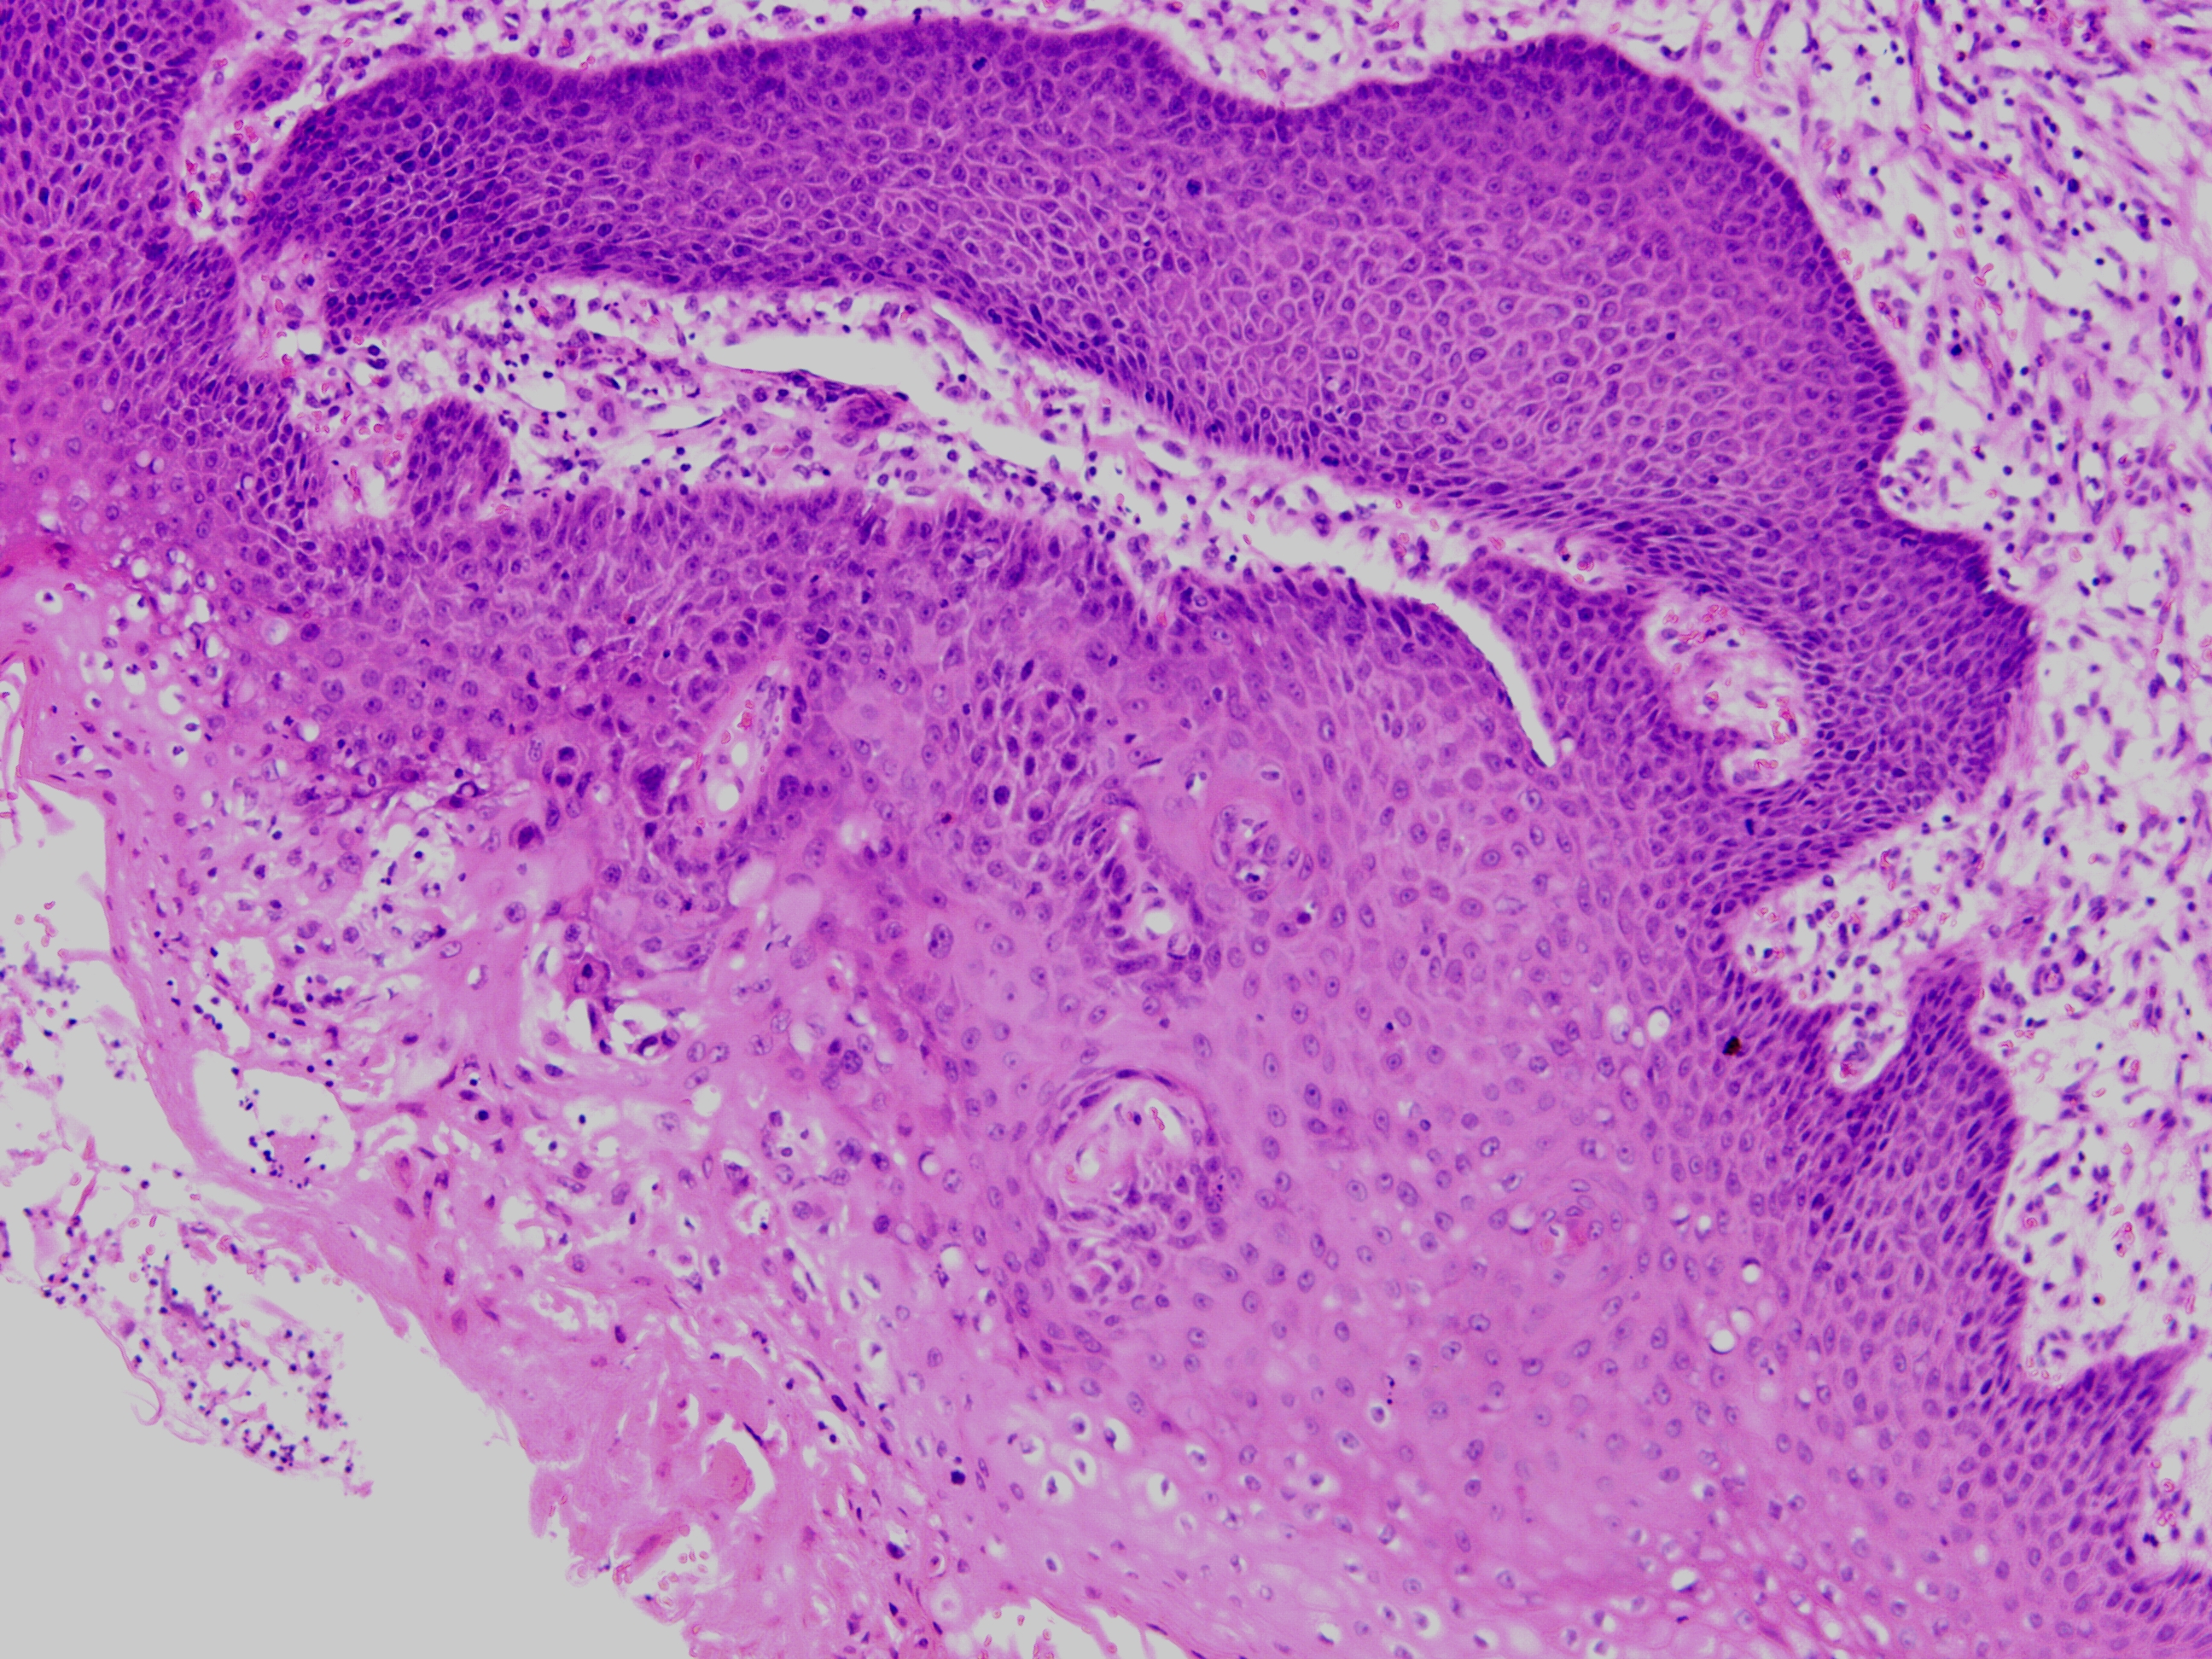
Figure 1. H&E, original magnification x100.
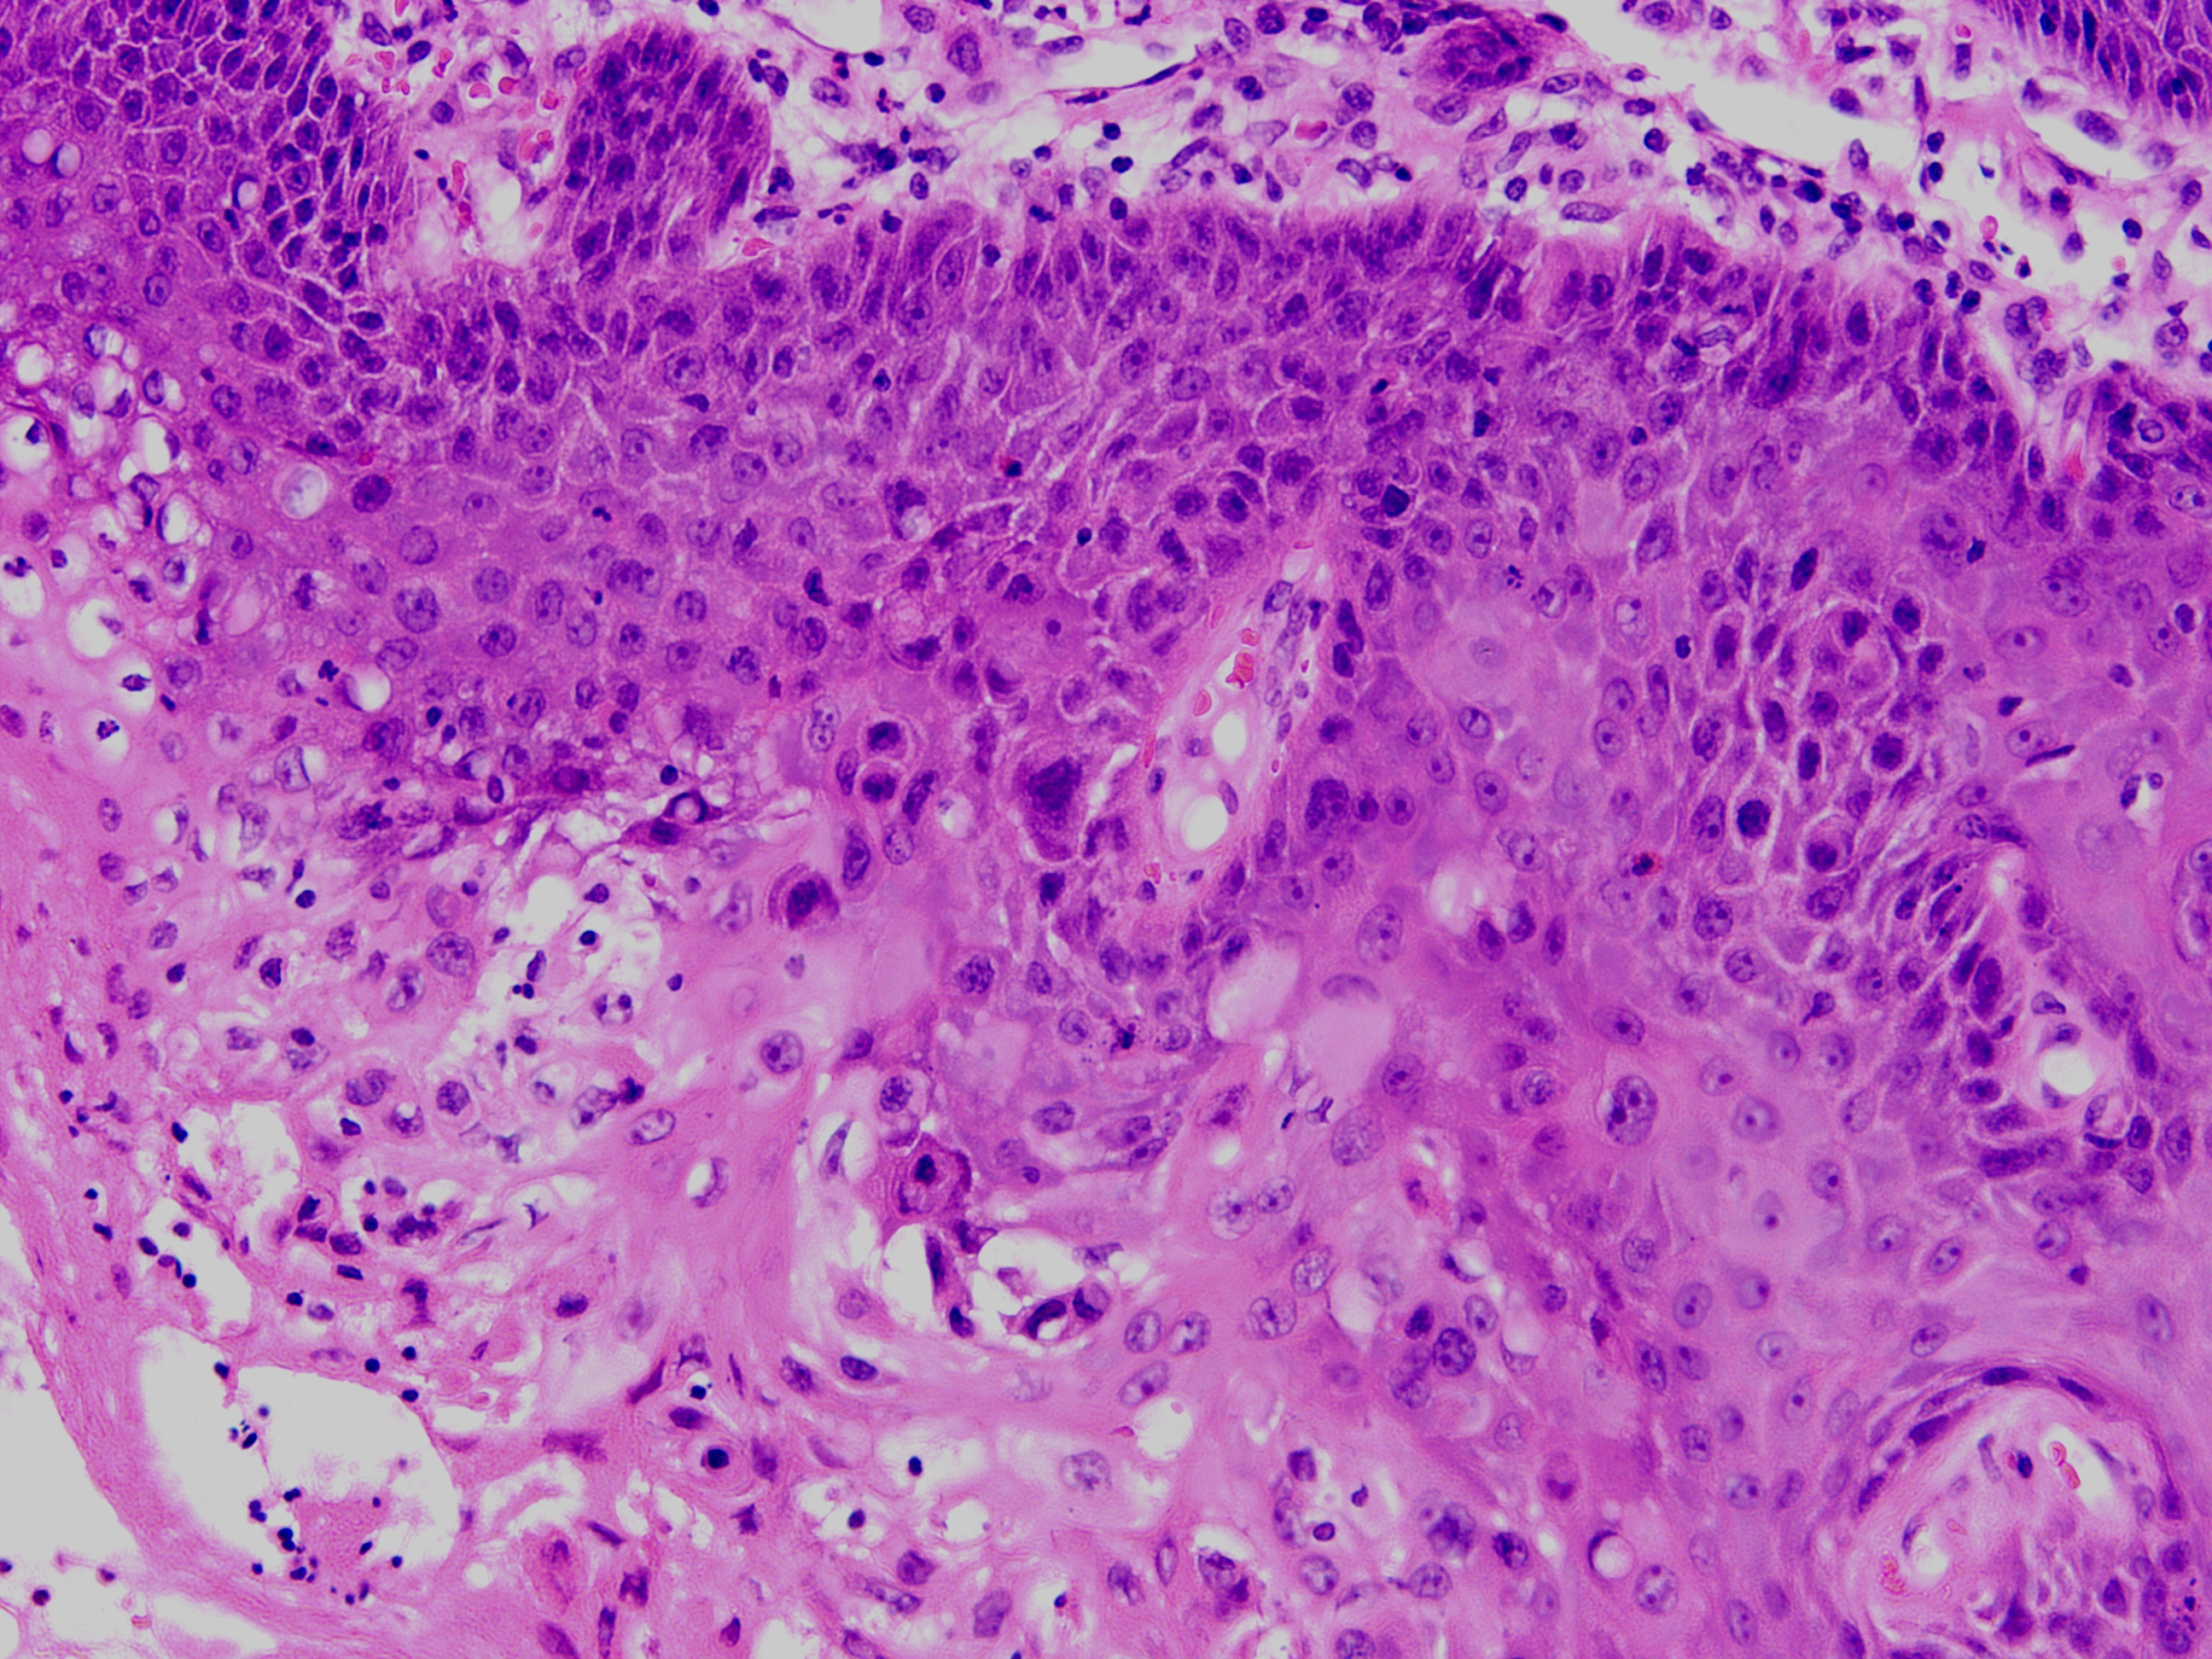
Figure 2. H&E, original magnification x200.
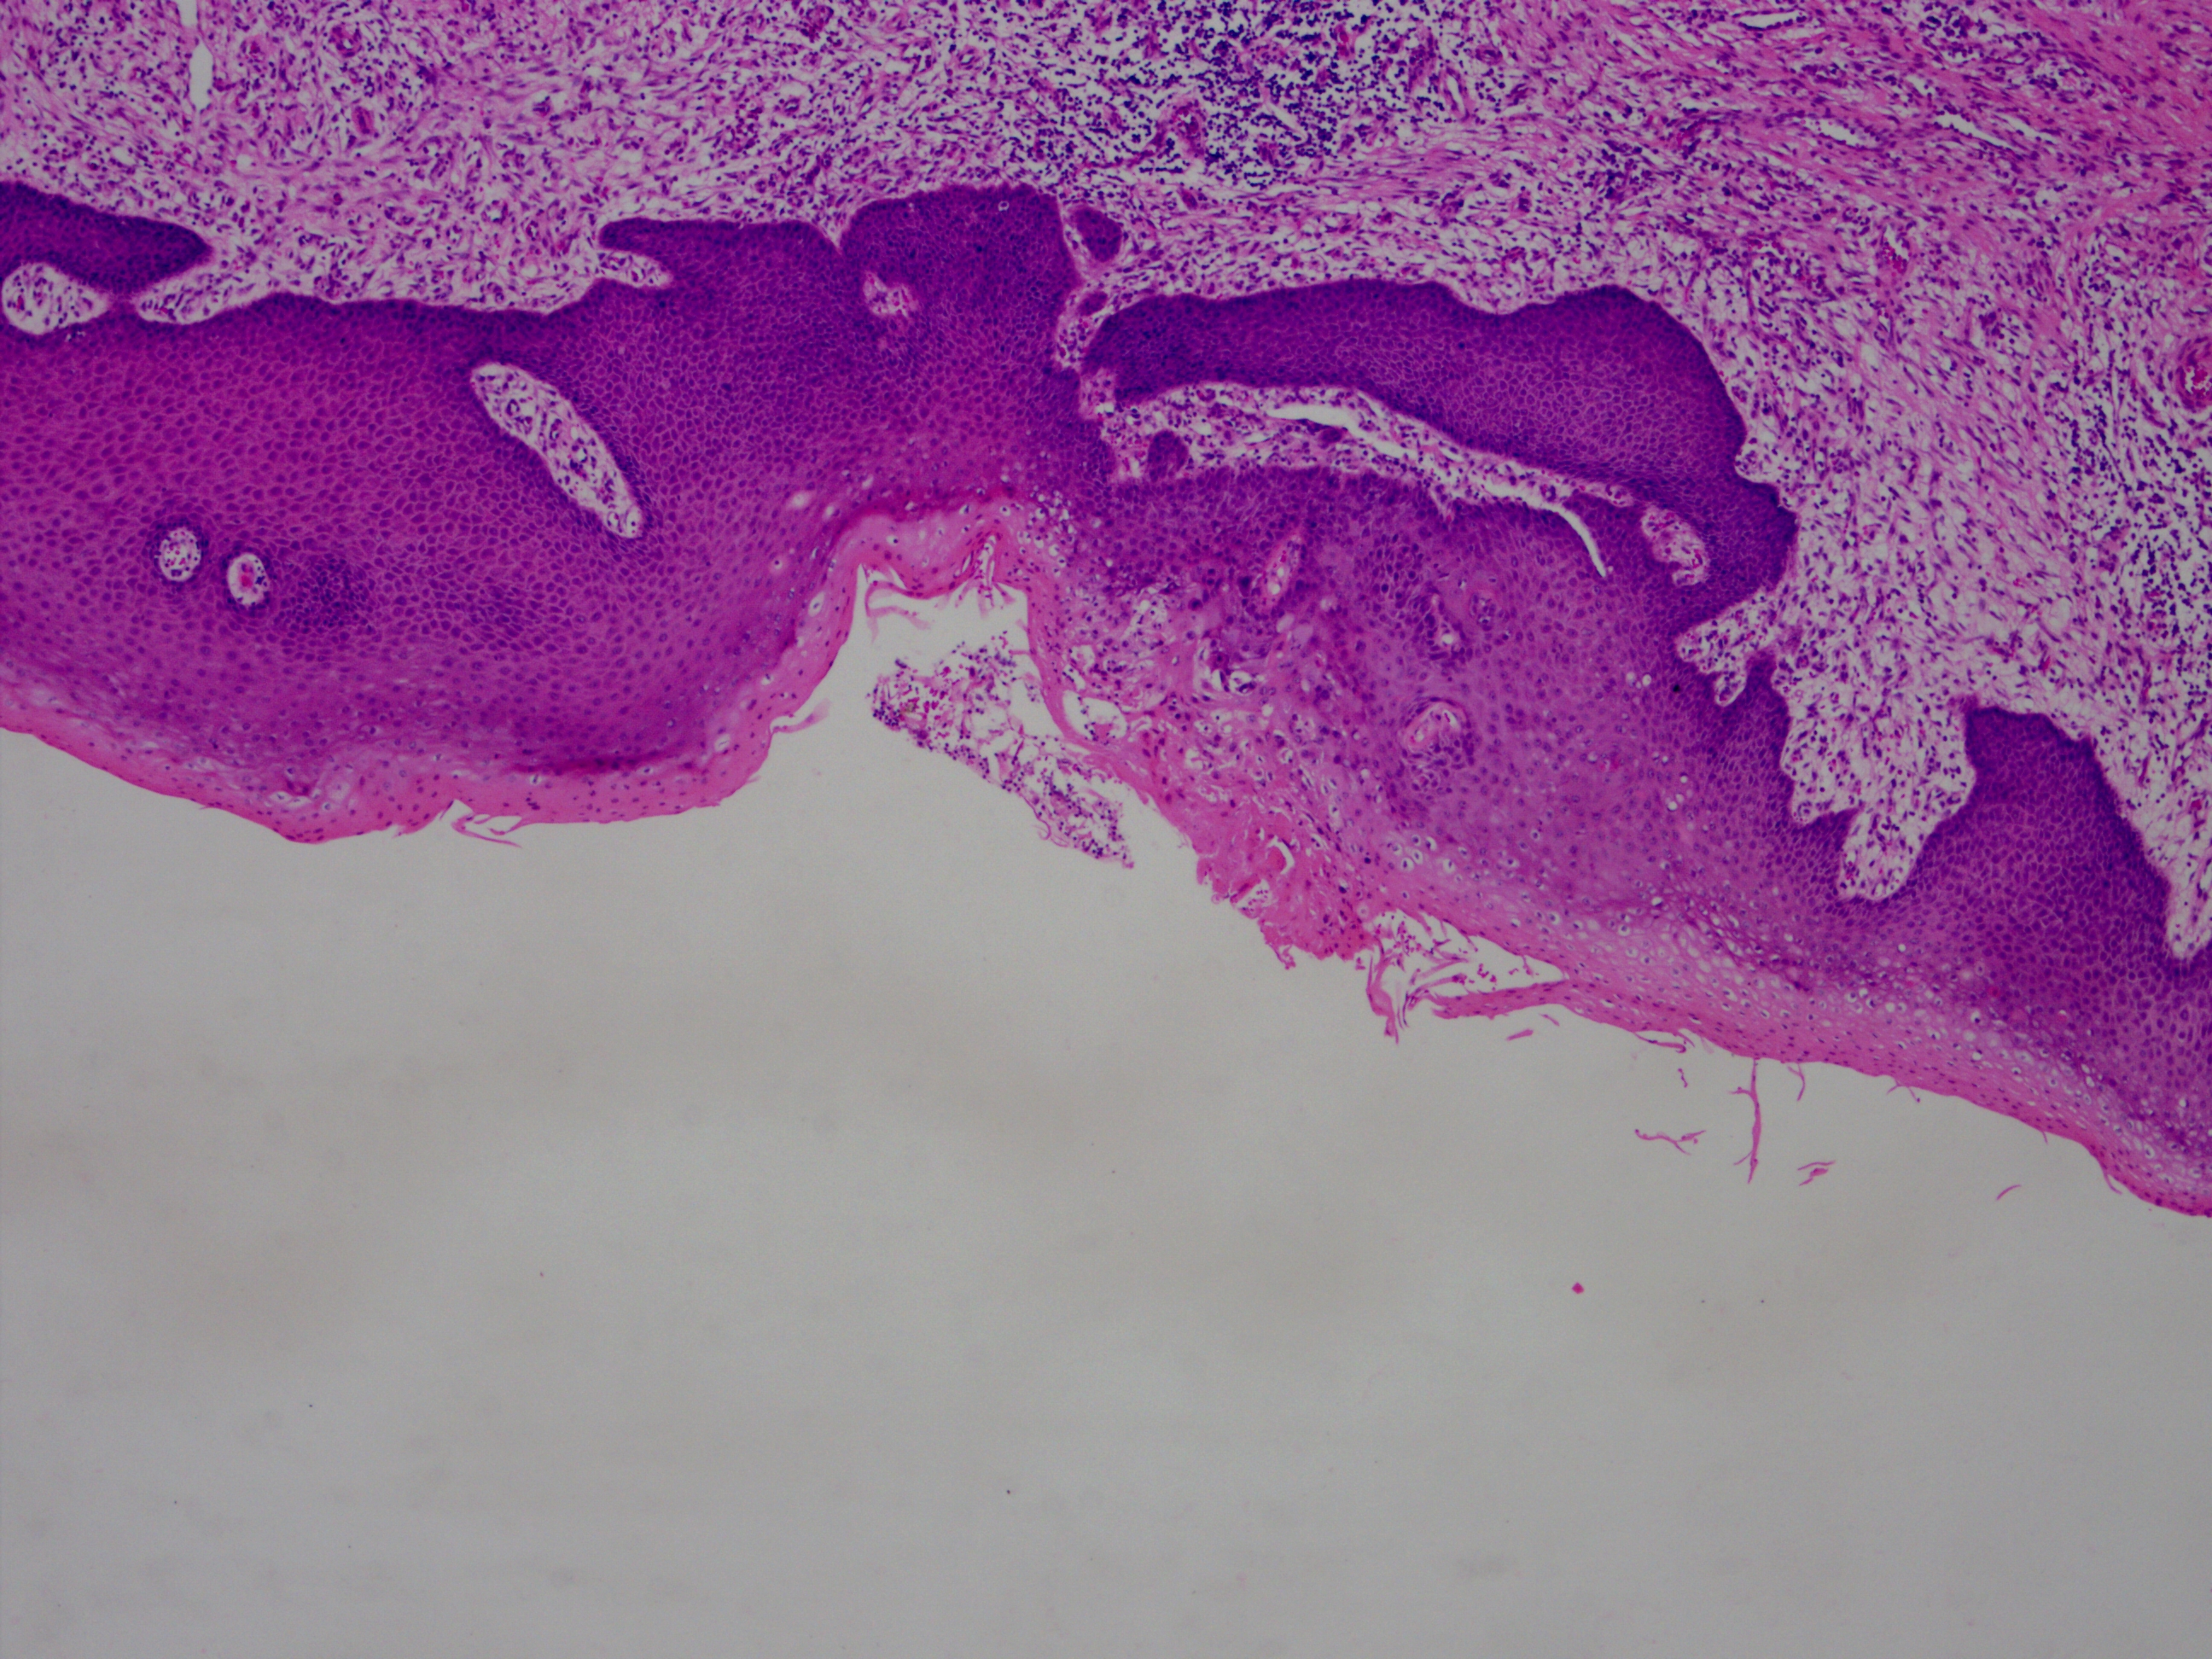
Figure 3. H&E, original magnification x40.
Paraffin section from the floor of the mouth, H&E: three views of one area from the lesion.
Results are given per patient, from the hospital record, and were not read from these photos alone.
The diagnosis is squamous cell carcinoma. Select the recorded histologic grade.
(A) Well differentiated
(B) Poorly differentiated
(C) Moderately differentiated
Answer: (A) Well differentiated.
The record shows no perineural invasion (PNI), intravascular tumor emboli or metastasis to head and neck lymph nodes. The record gives the resection margin as negative.